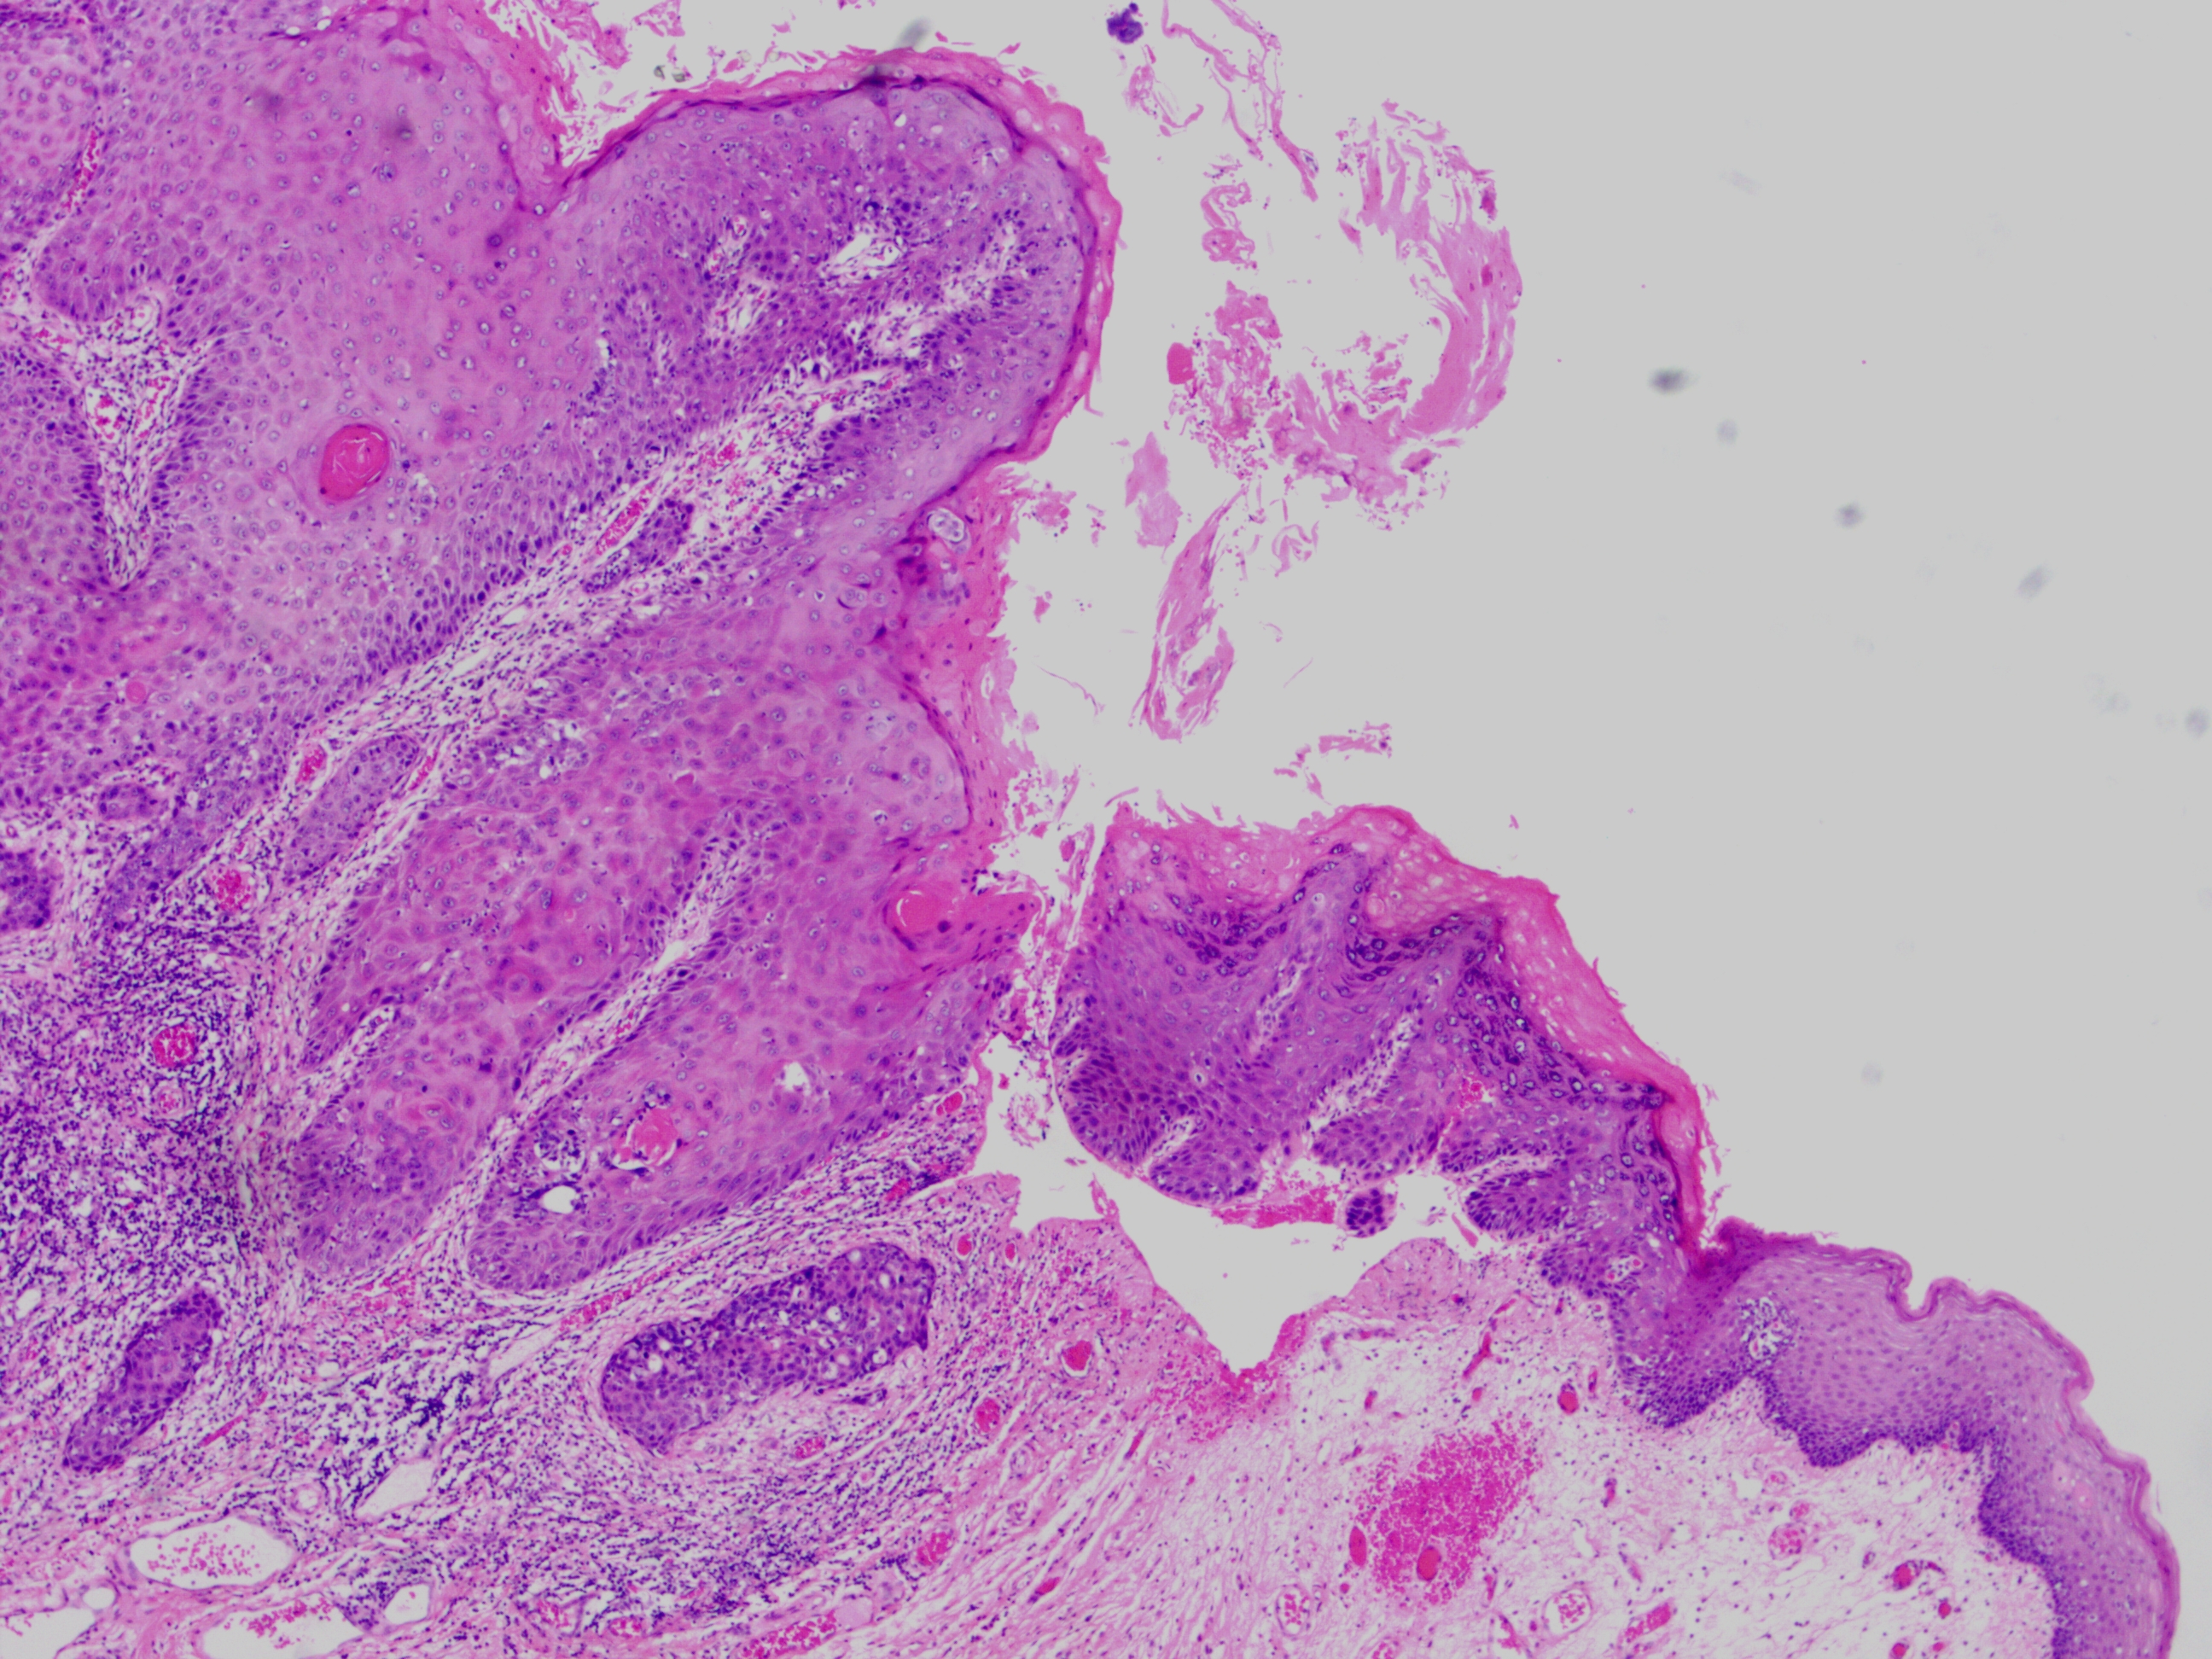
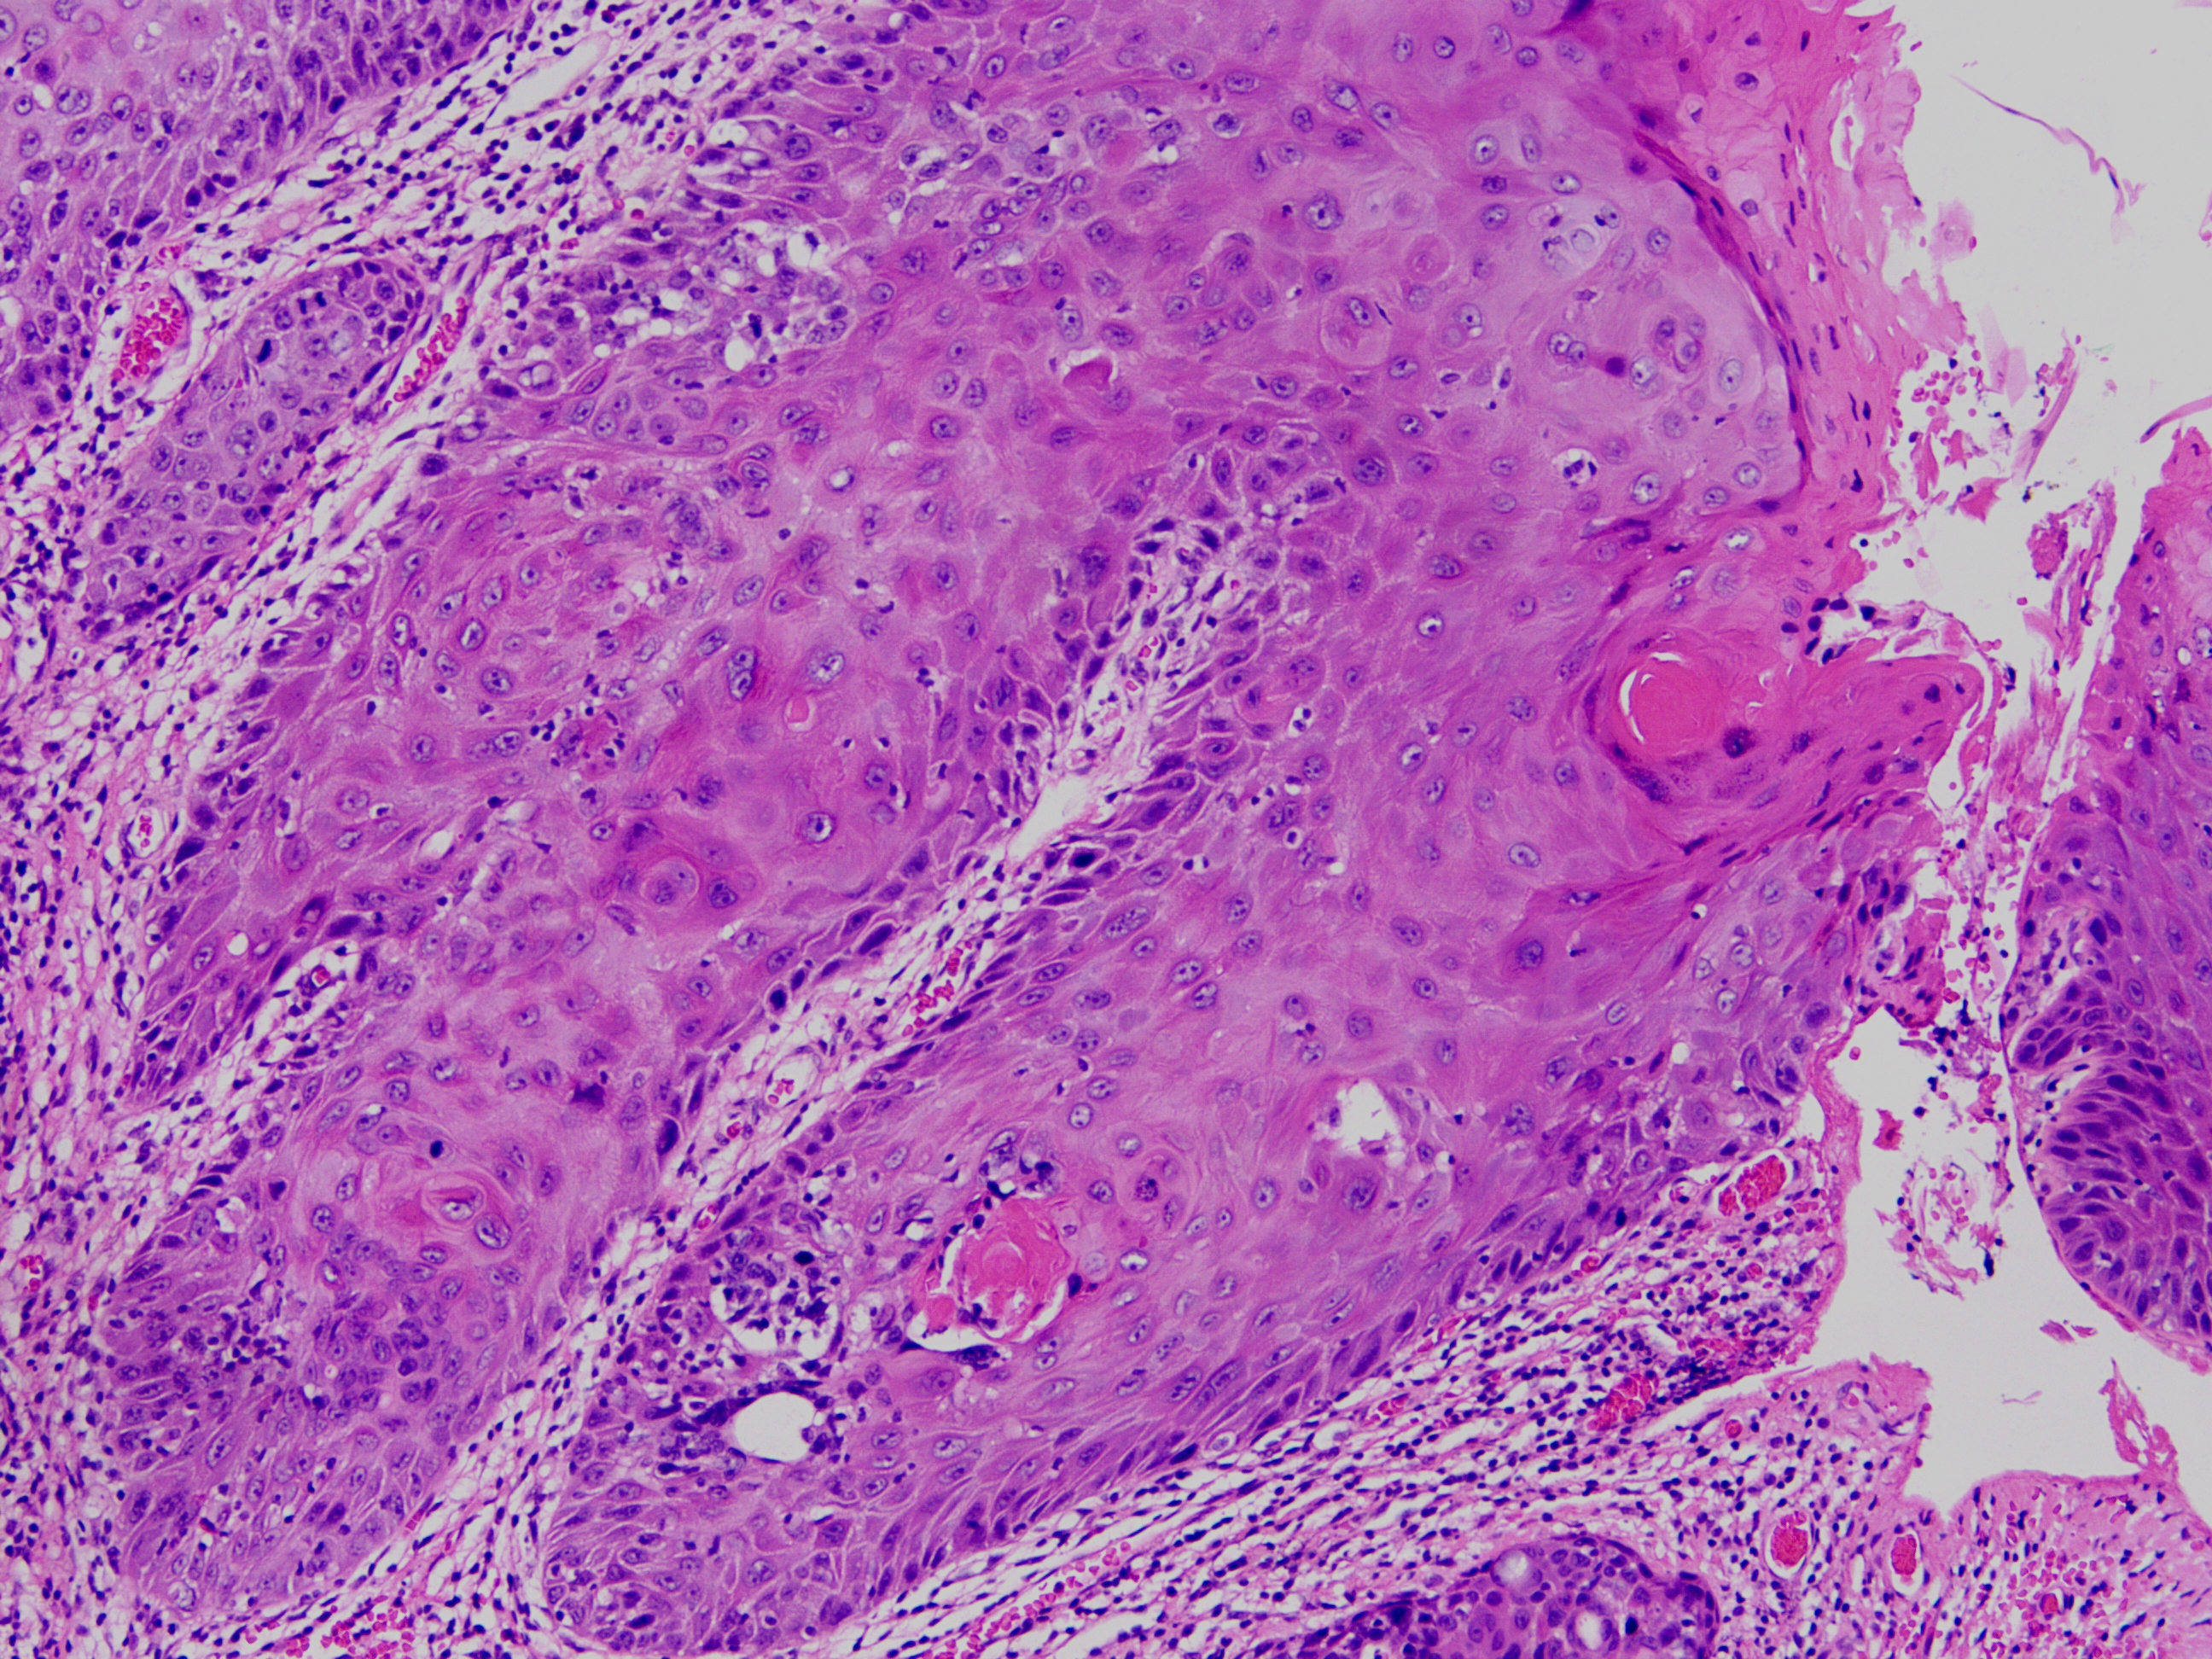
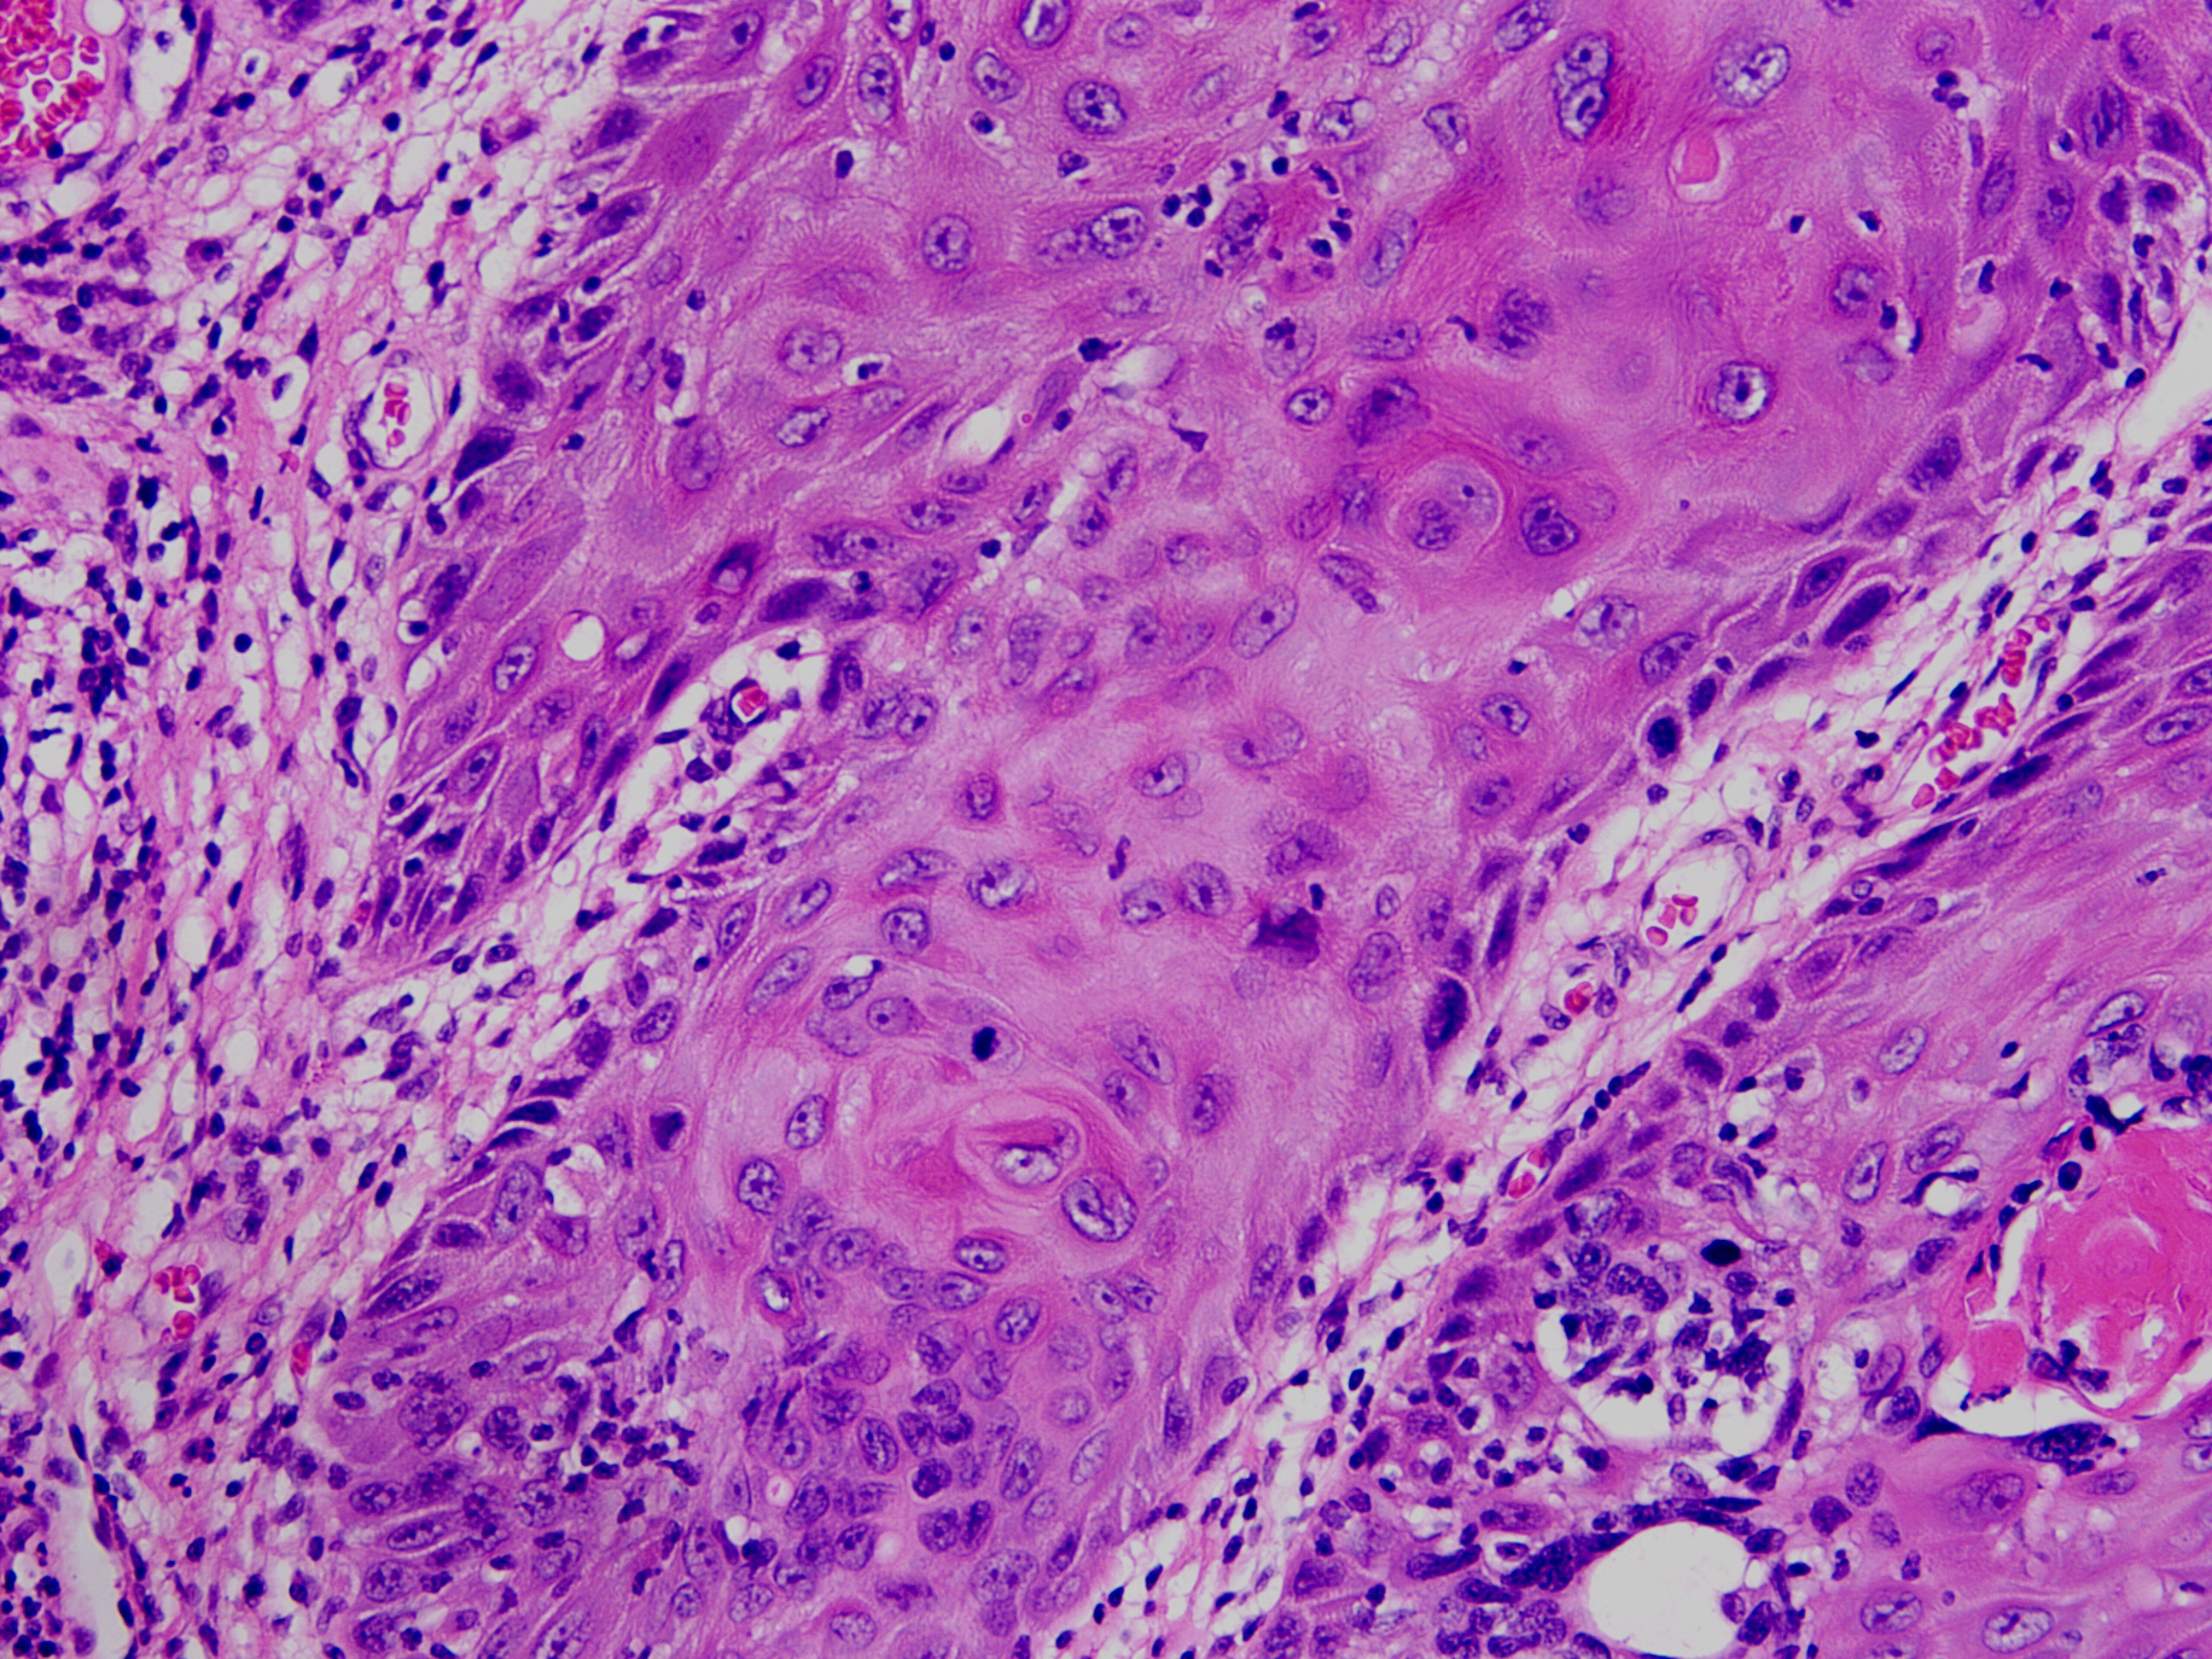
H&E section from the tongue showing the tumor at original magnifications of x40, x100 and x200, in that order.
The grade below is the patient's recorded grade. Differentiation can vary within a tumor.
The tumor was diagnosed as moderately differentiated squamous cell carcinoma of the tongue.